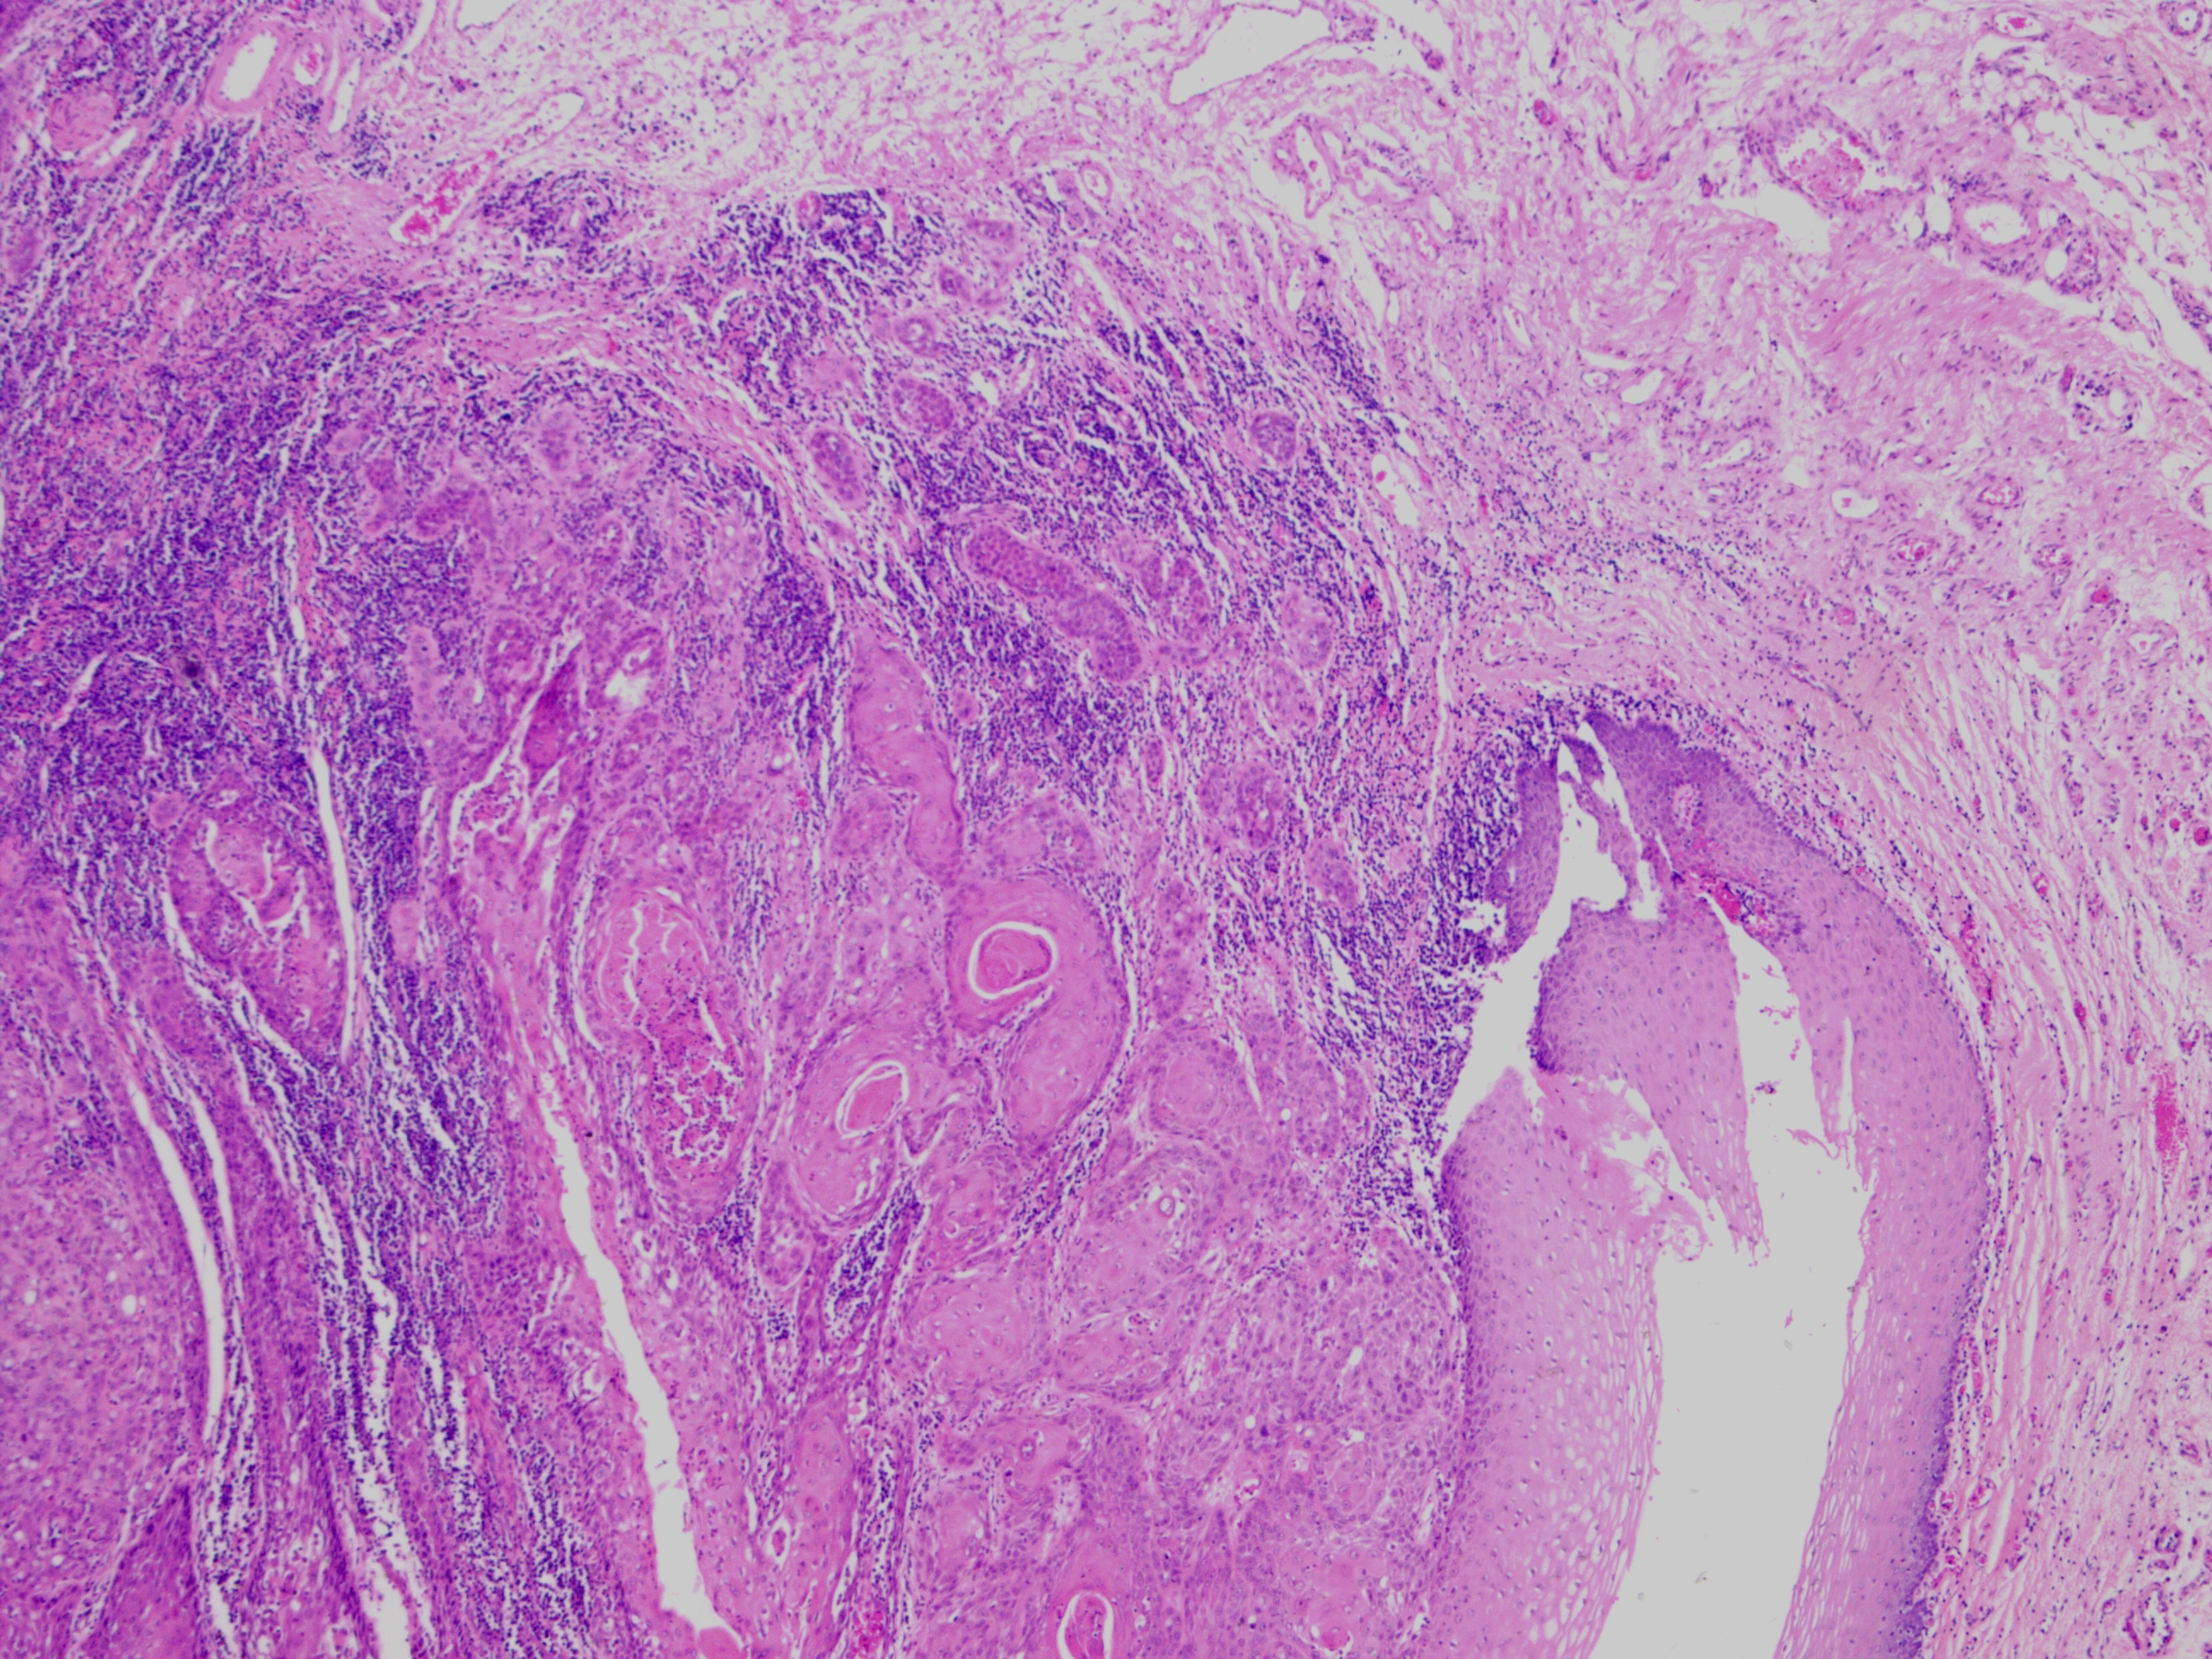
Image 1: H&E stain, ×40.
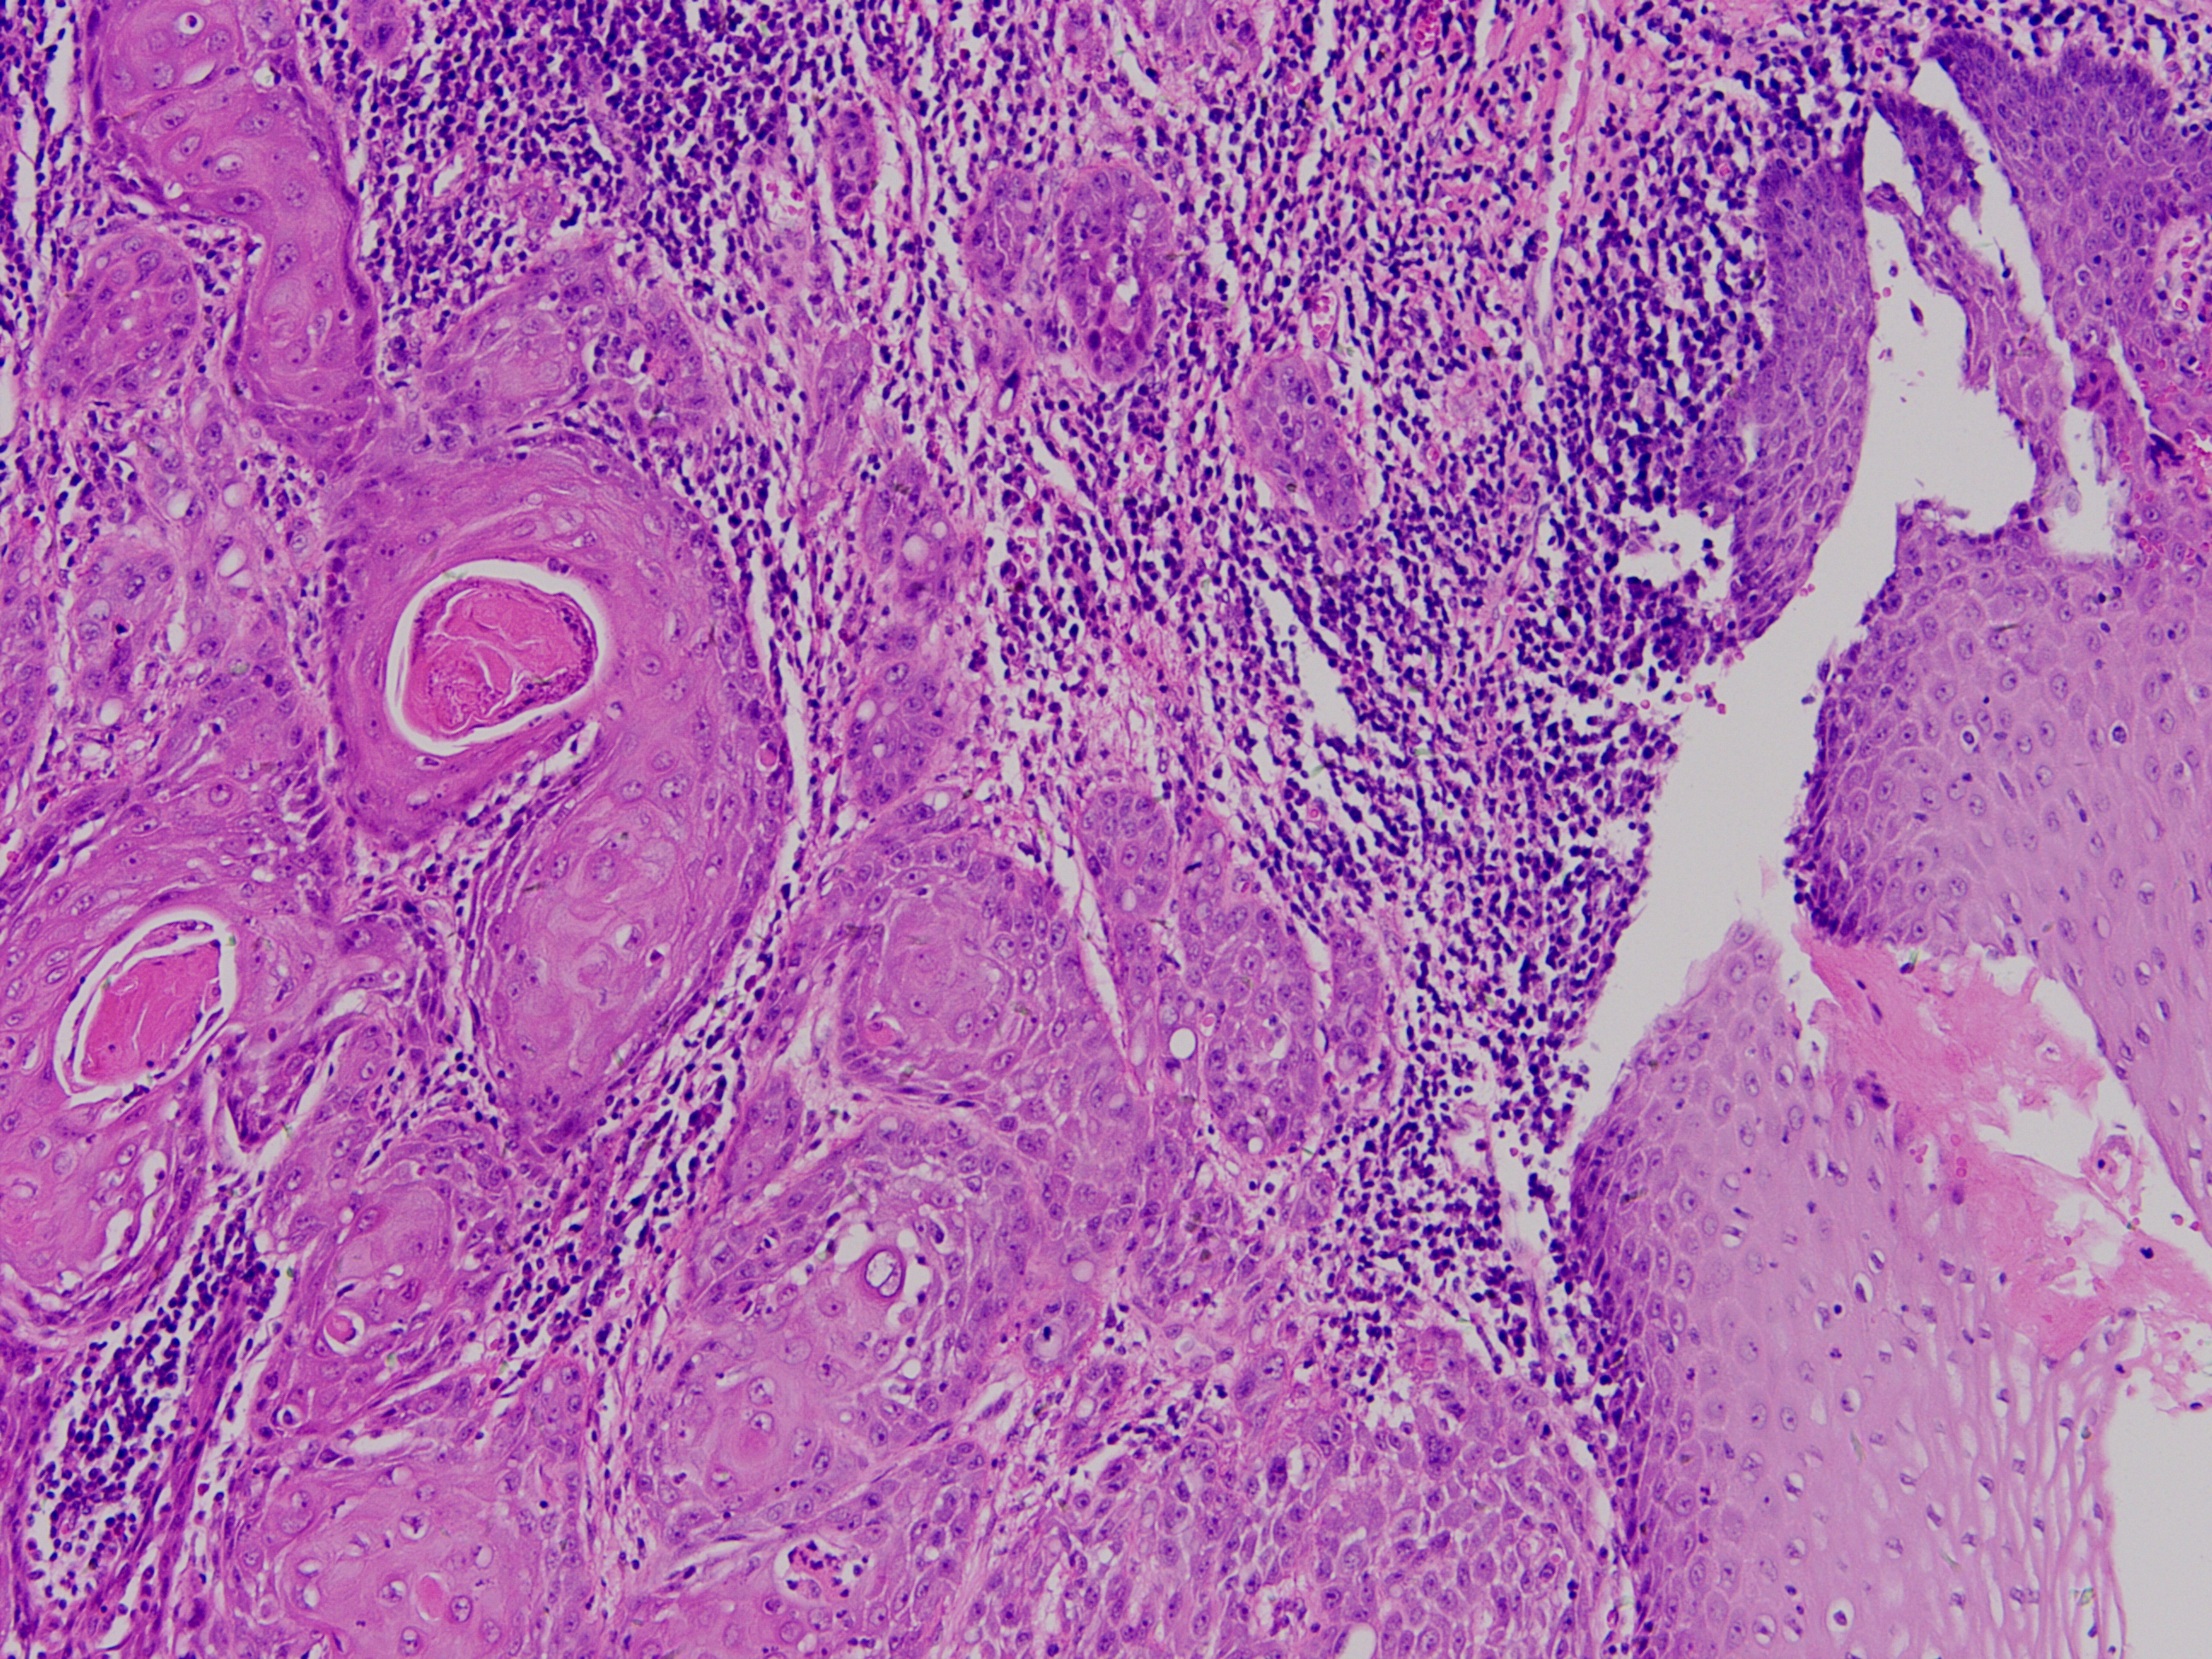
Image 2: H&E stain, ×100.
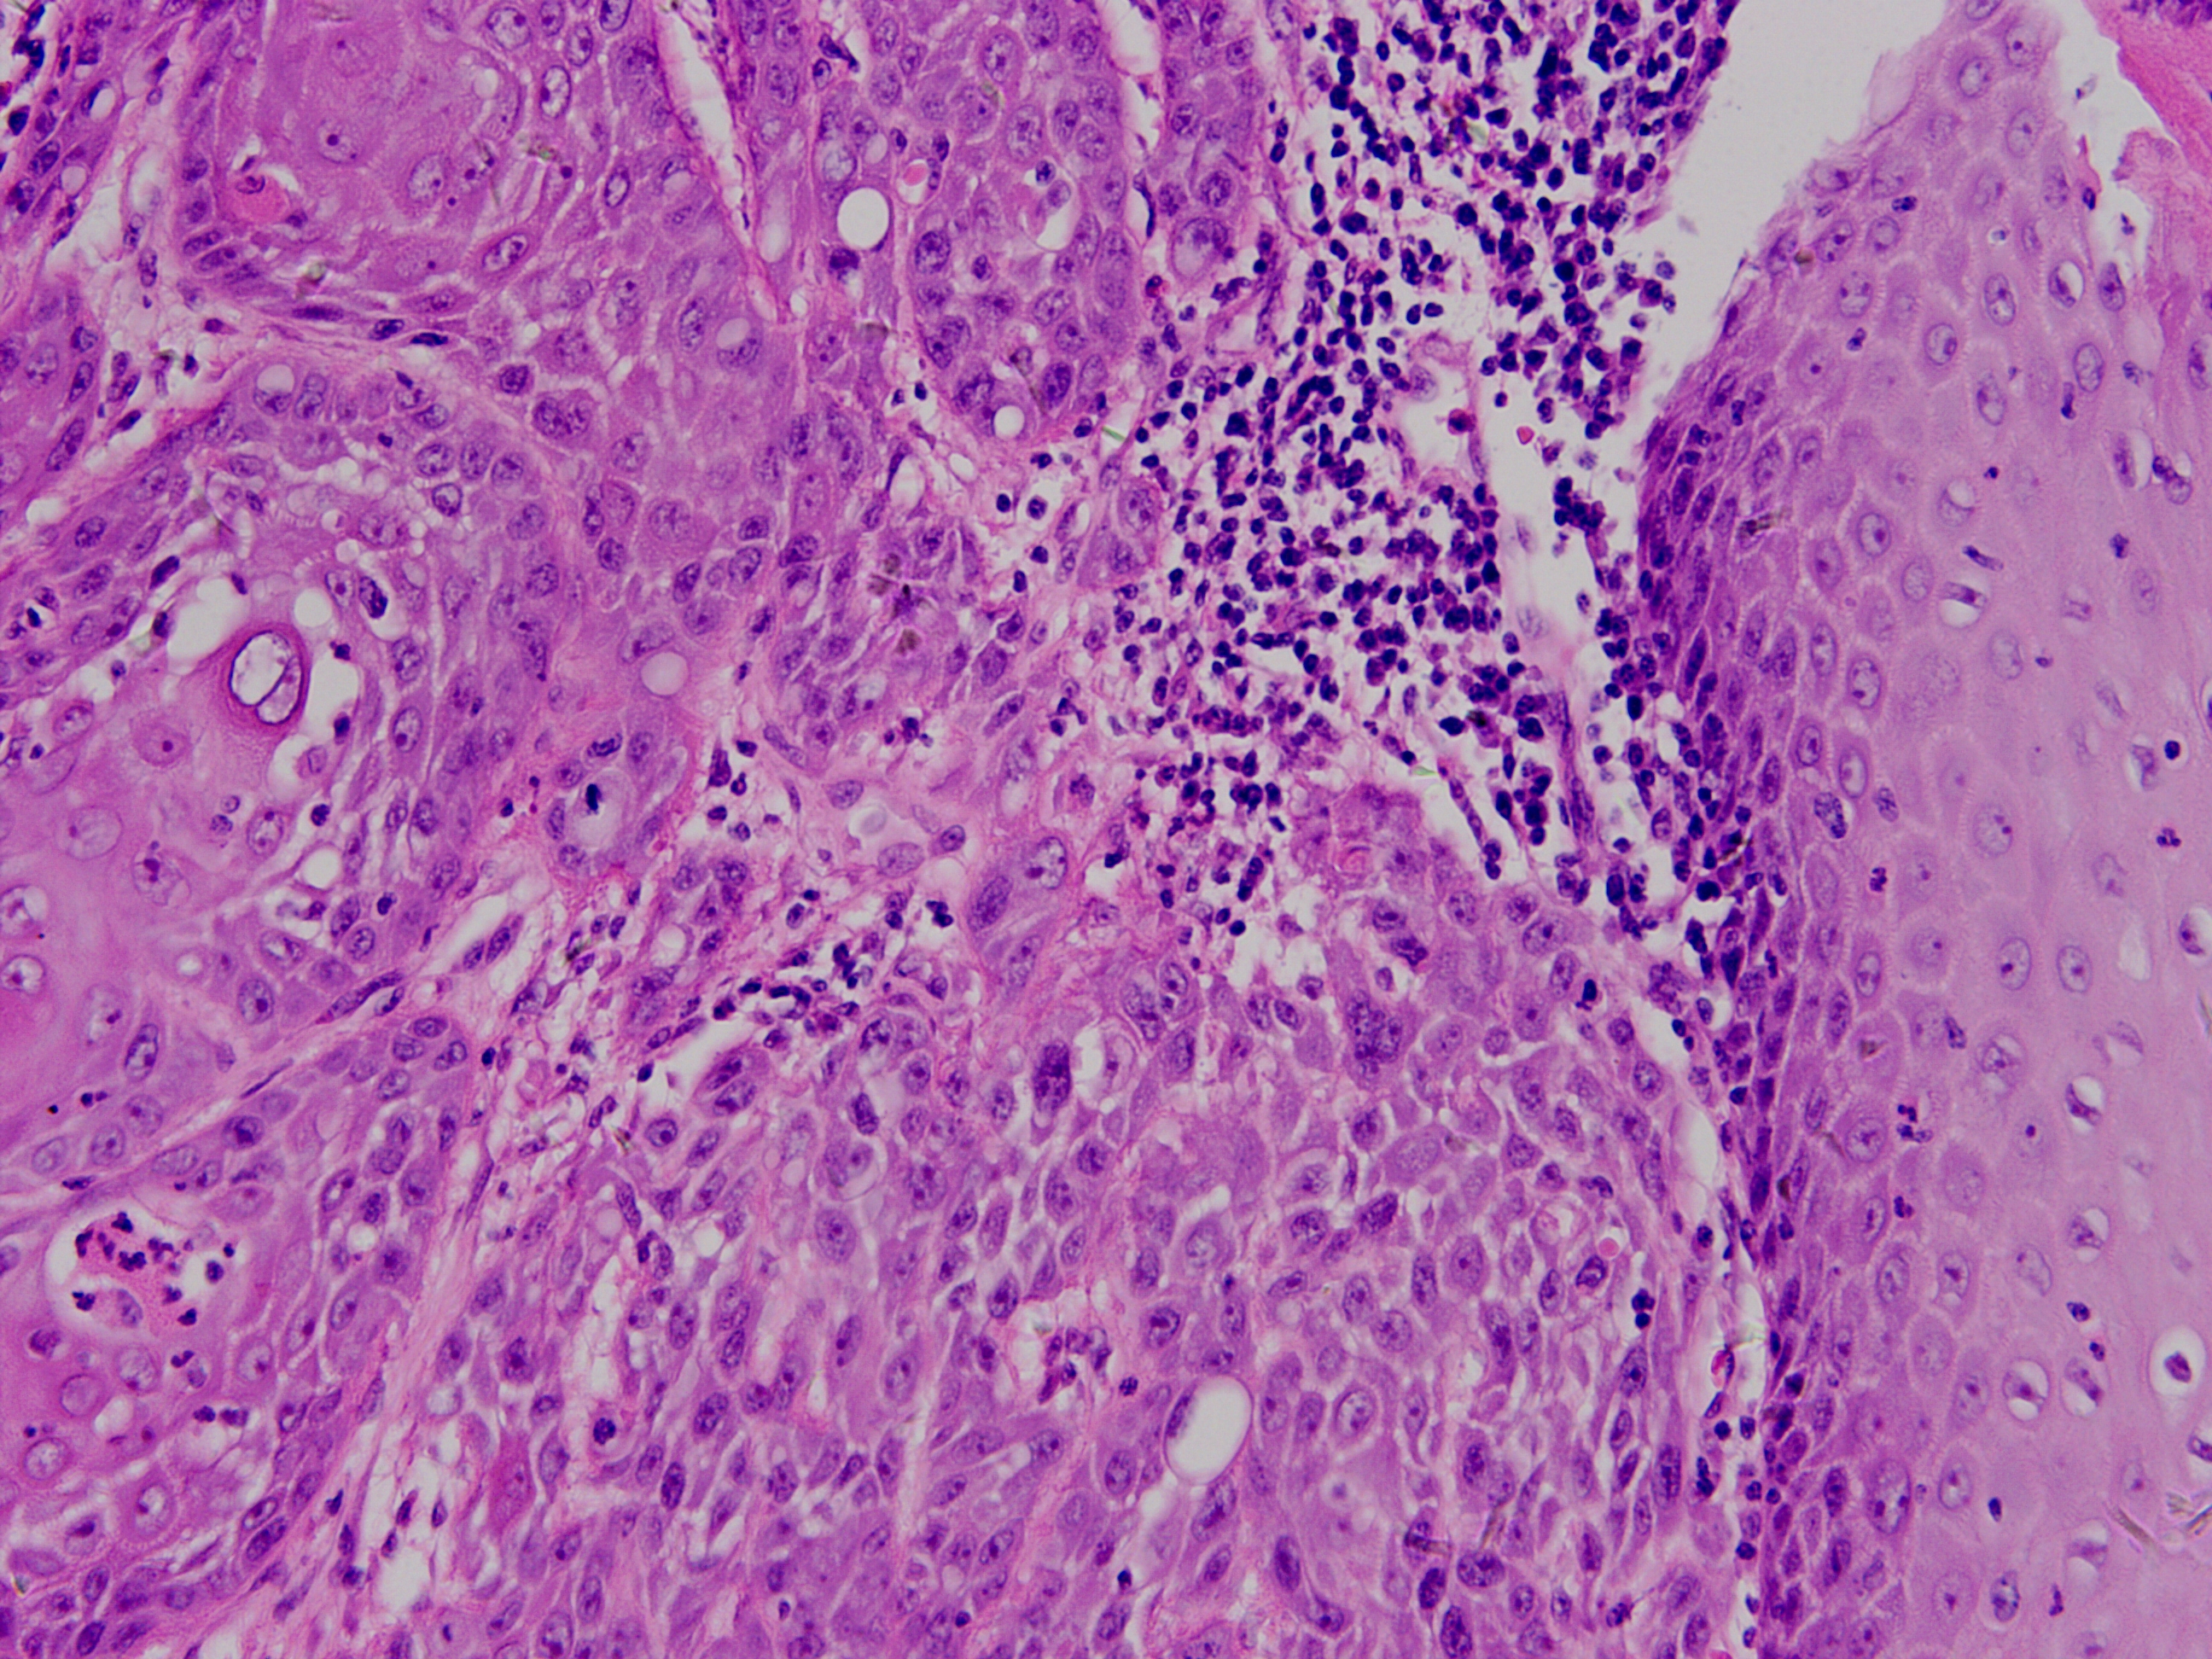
Image 3: H&E stain, ×200.
Light microscopy, hematoxylin and eosin stain, tissue from the gingiva or jaw. In view is the tumor.
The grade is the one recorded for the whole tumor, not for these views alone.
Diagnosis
Moderately differentiated squamous cell carcinoma (G2).